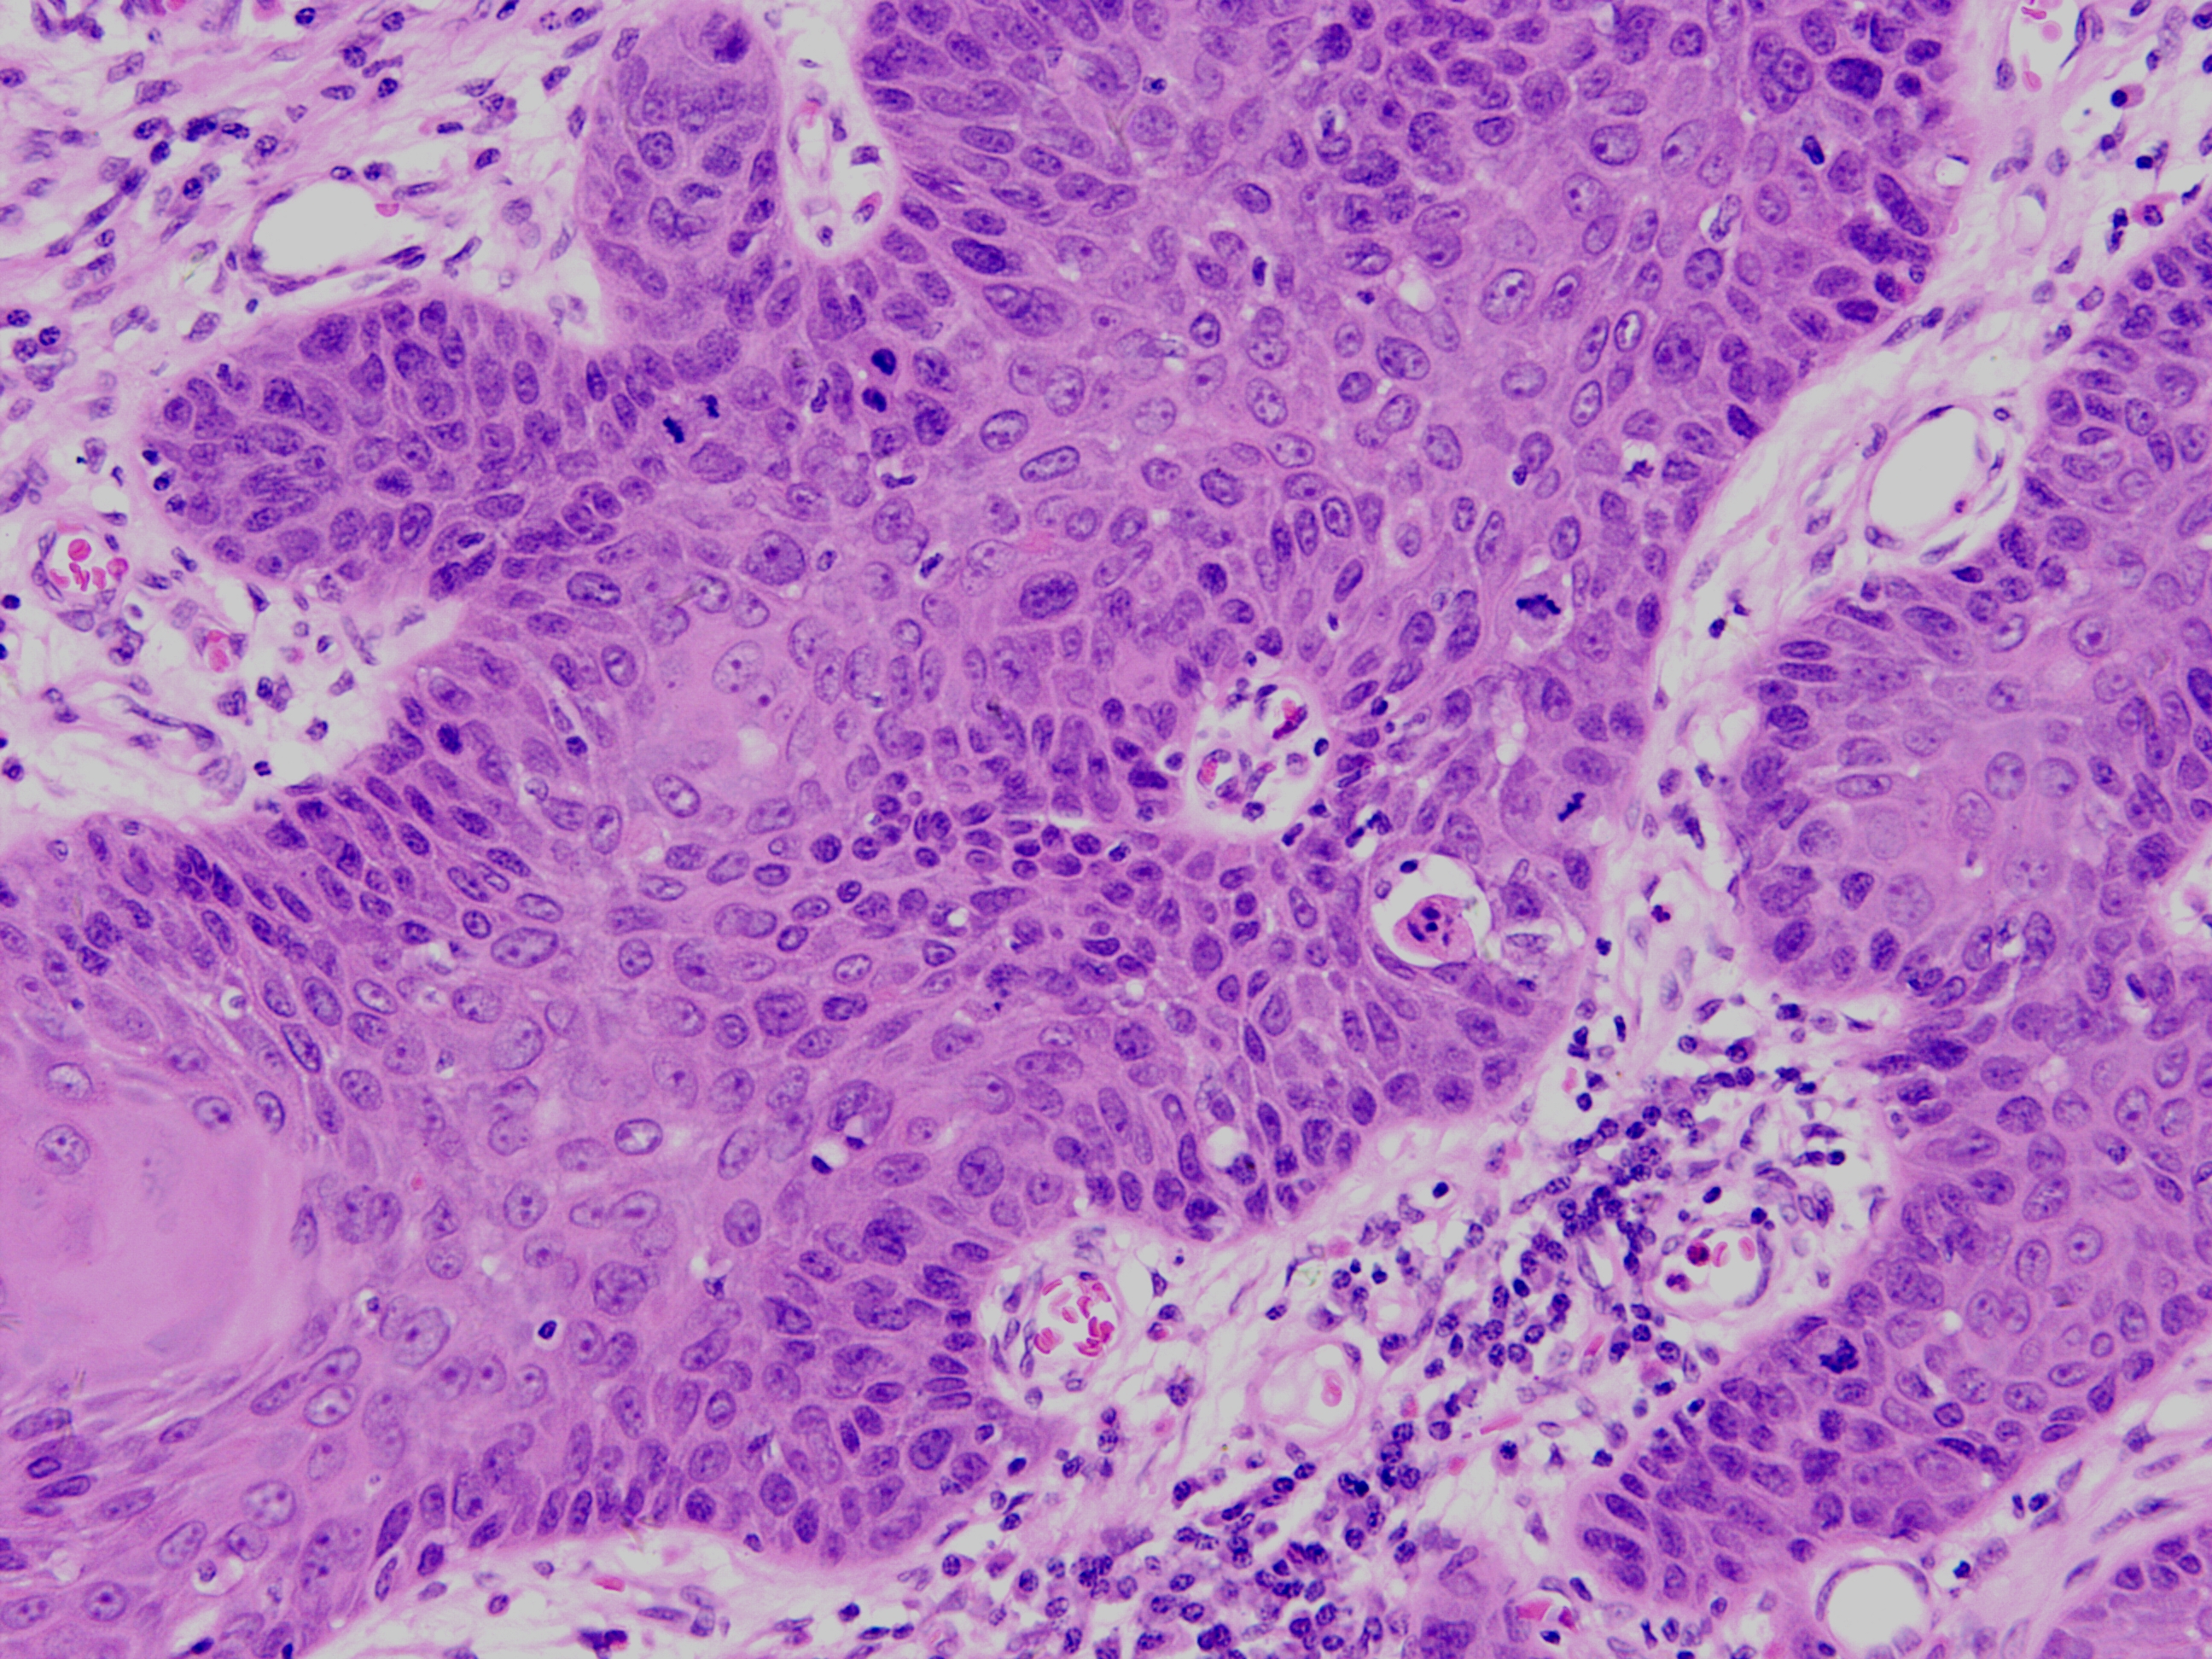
Figure 1. H&E, total magnification 200×.
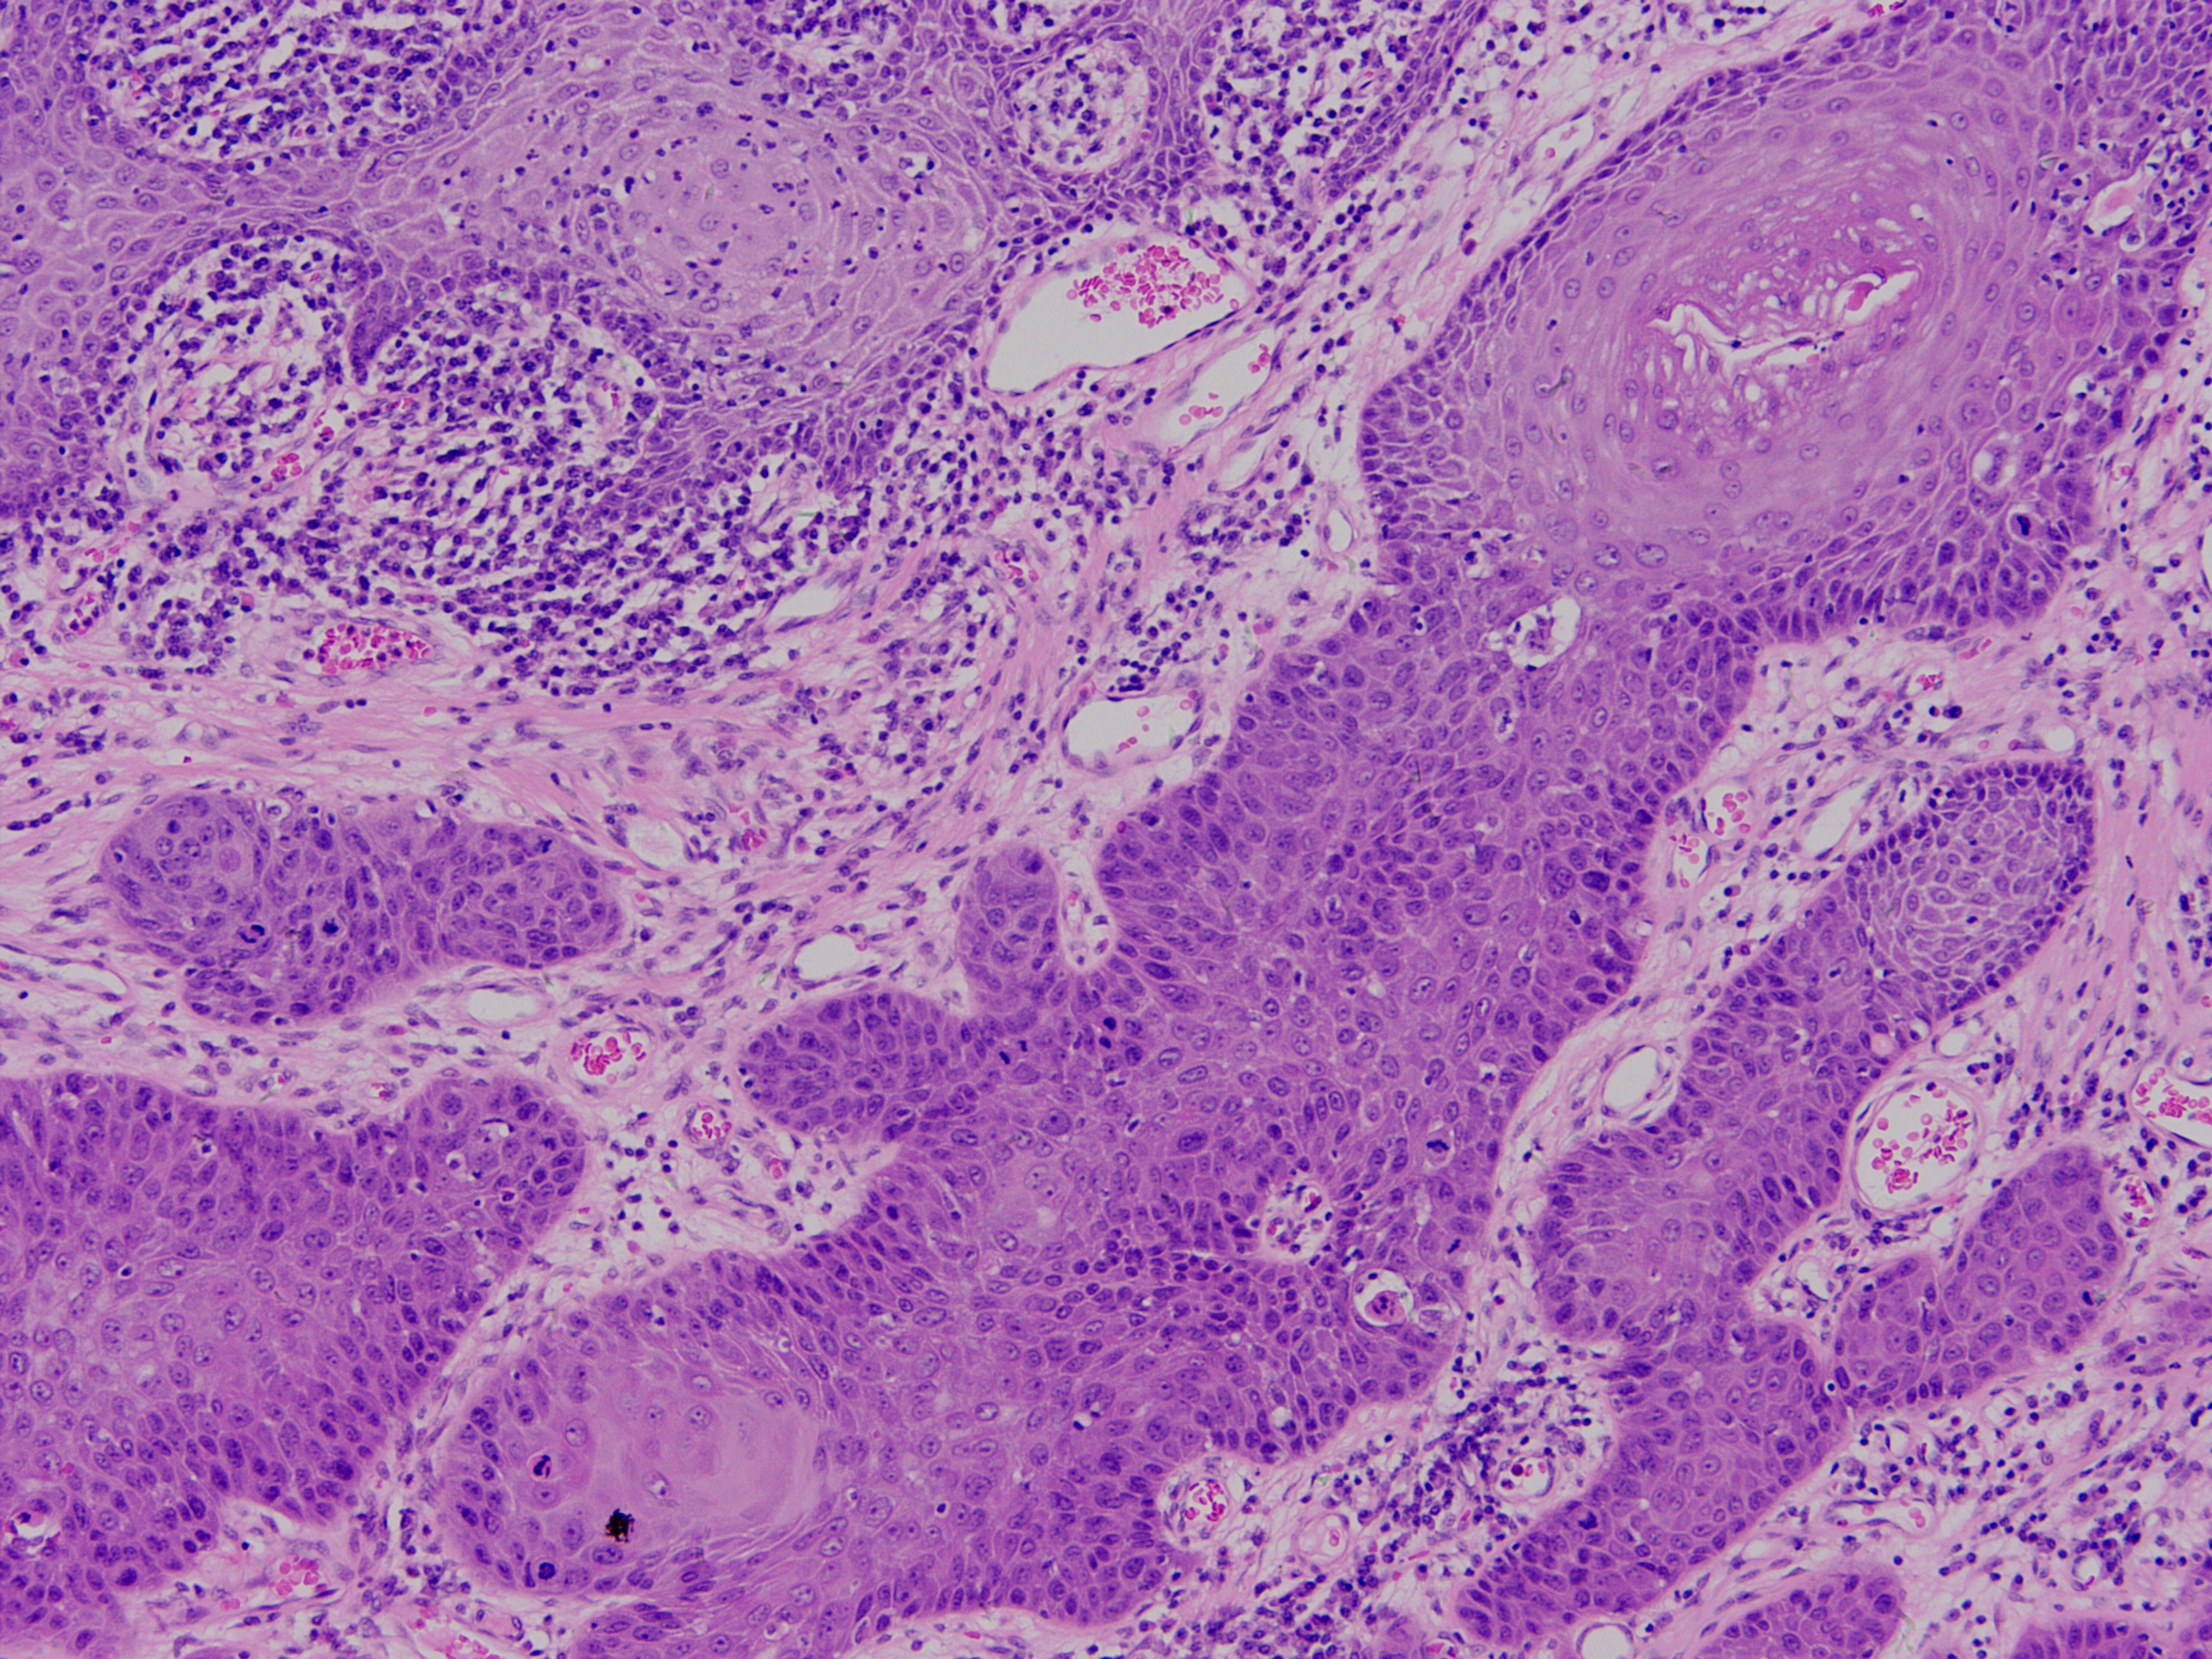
Figure 2. H&E, total magnification 100×.
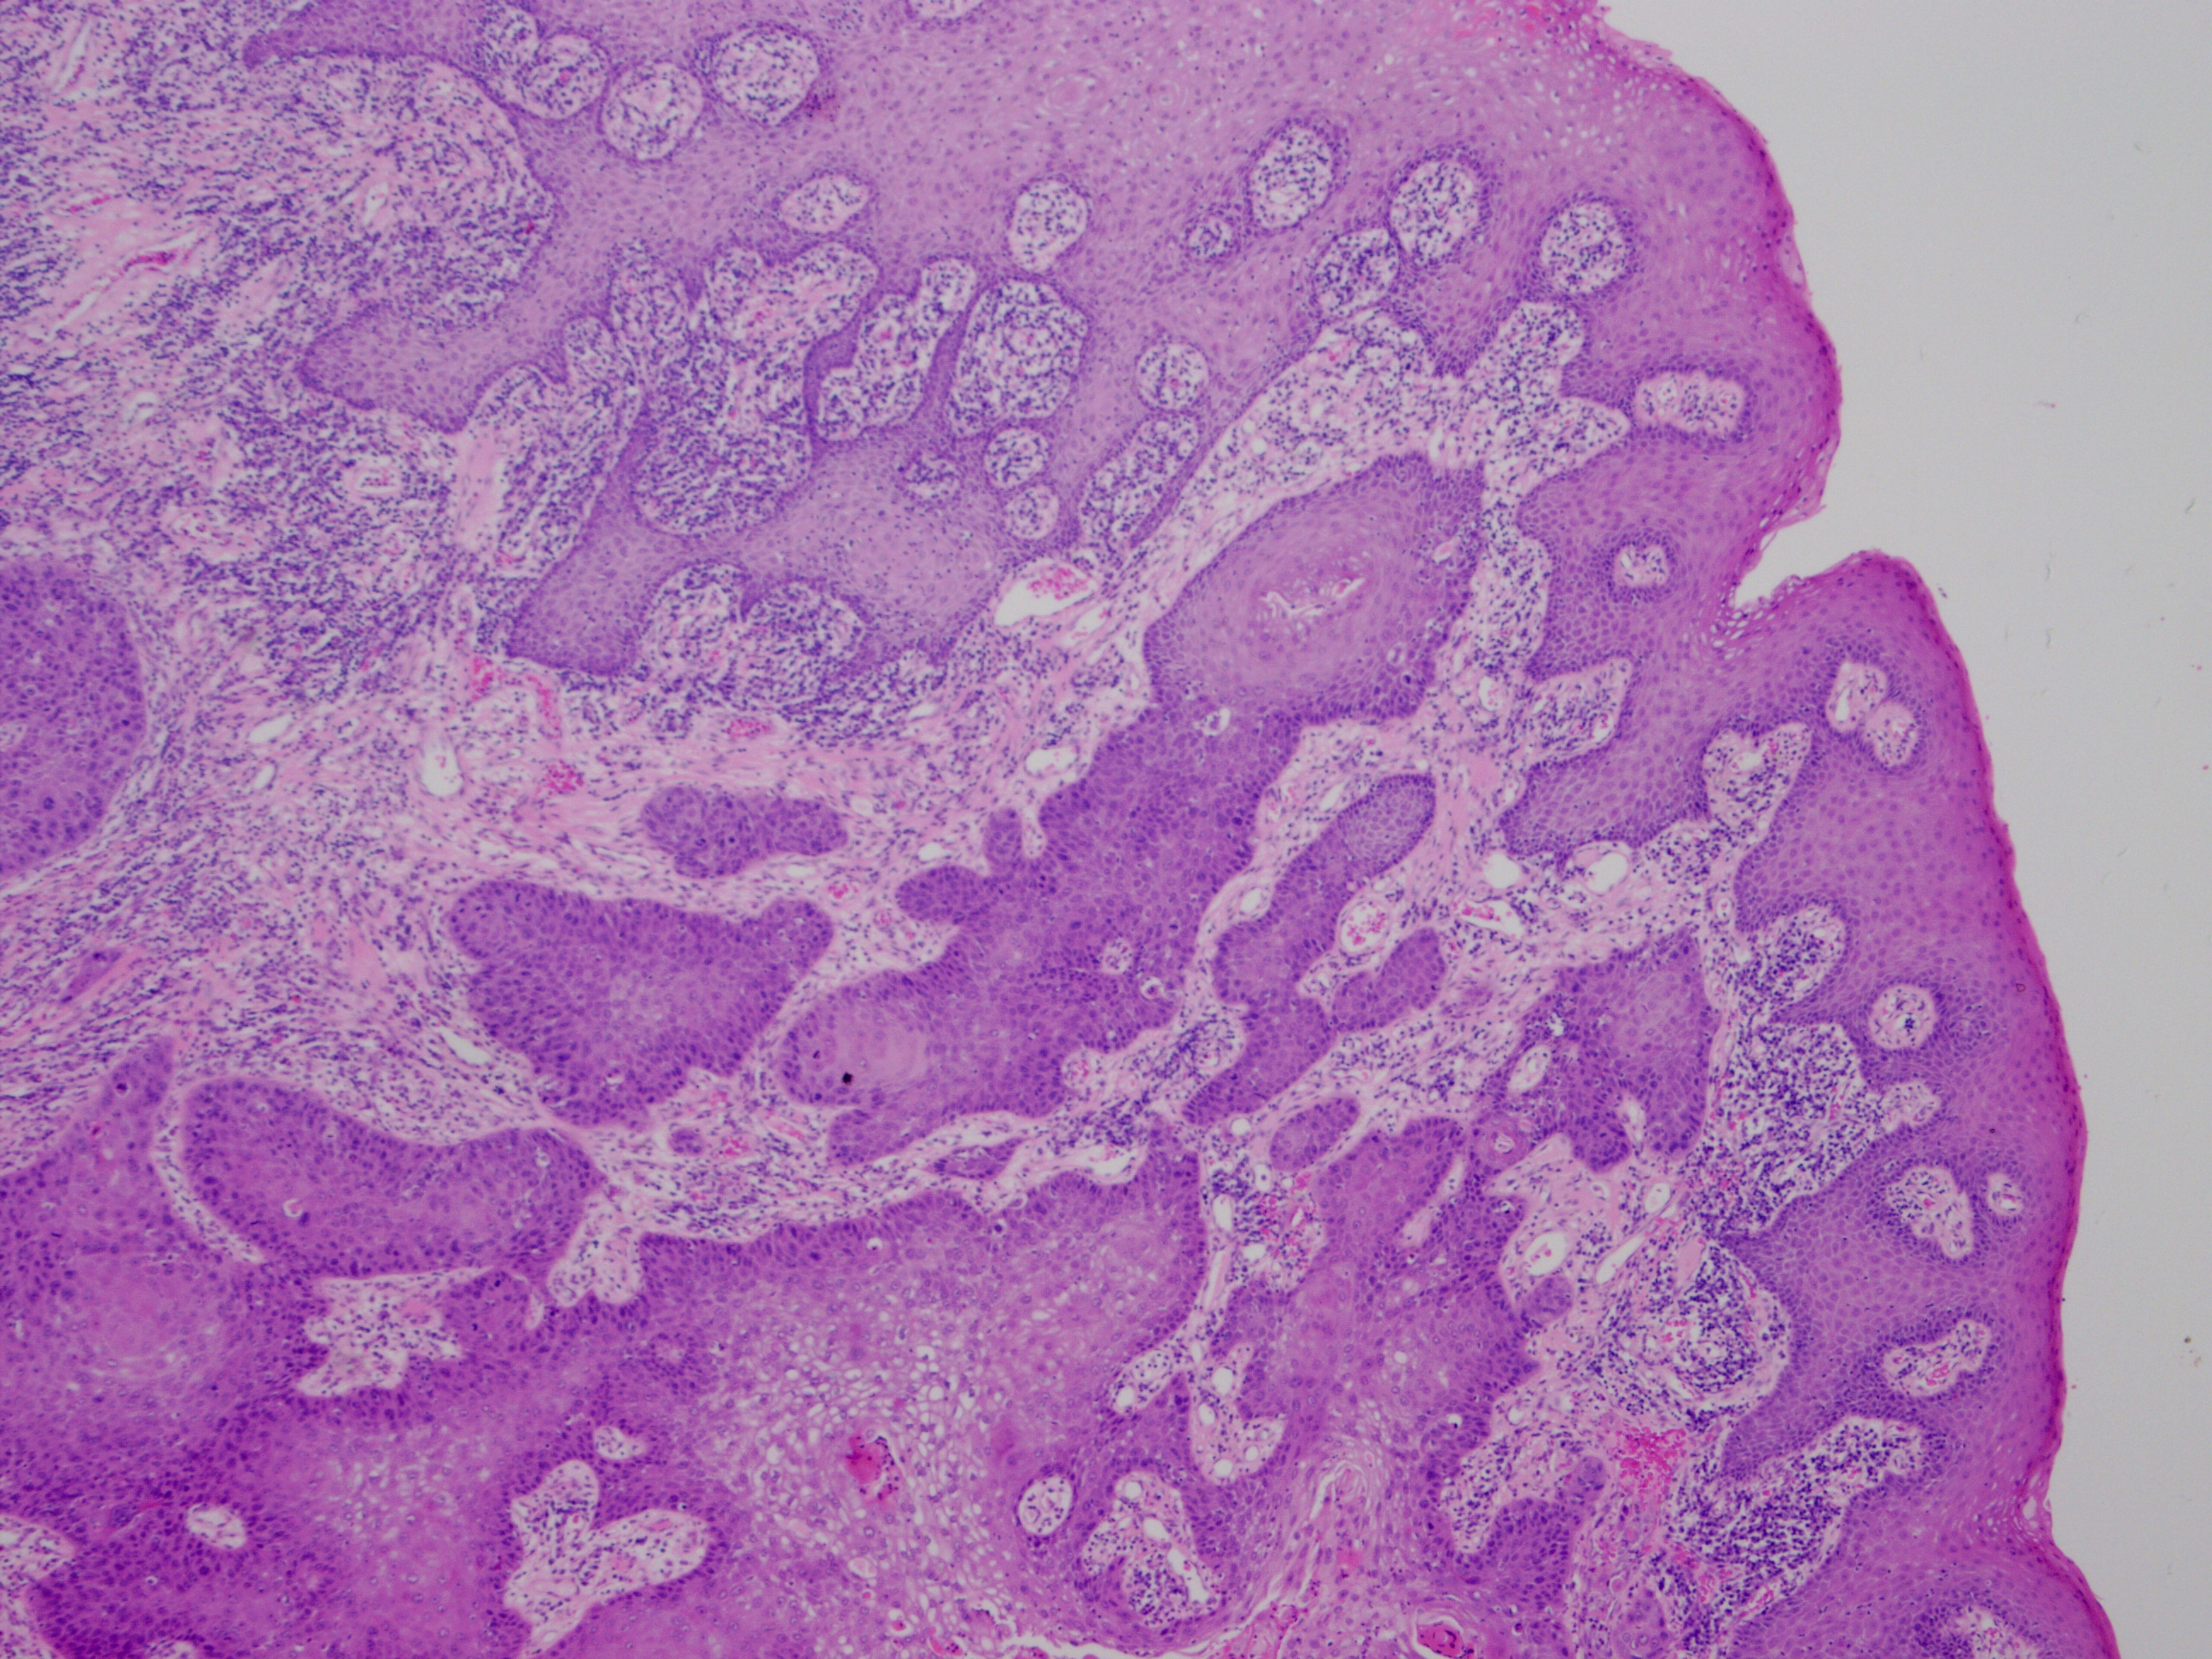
Figure 3. H&E, total magnification 40×.
Paraffin section from the gingiva or jaw, H&E: three views of one area from the tumor.
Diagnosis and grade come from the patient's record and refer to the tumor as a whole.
The recorded diagnosis is well differentiated oral squamous cell carcinoma.